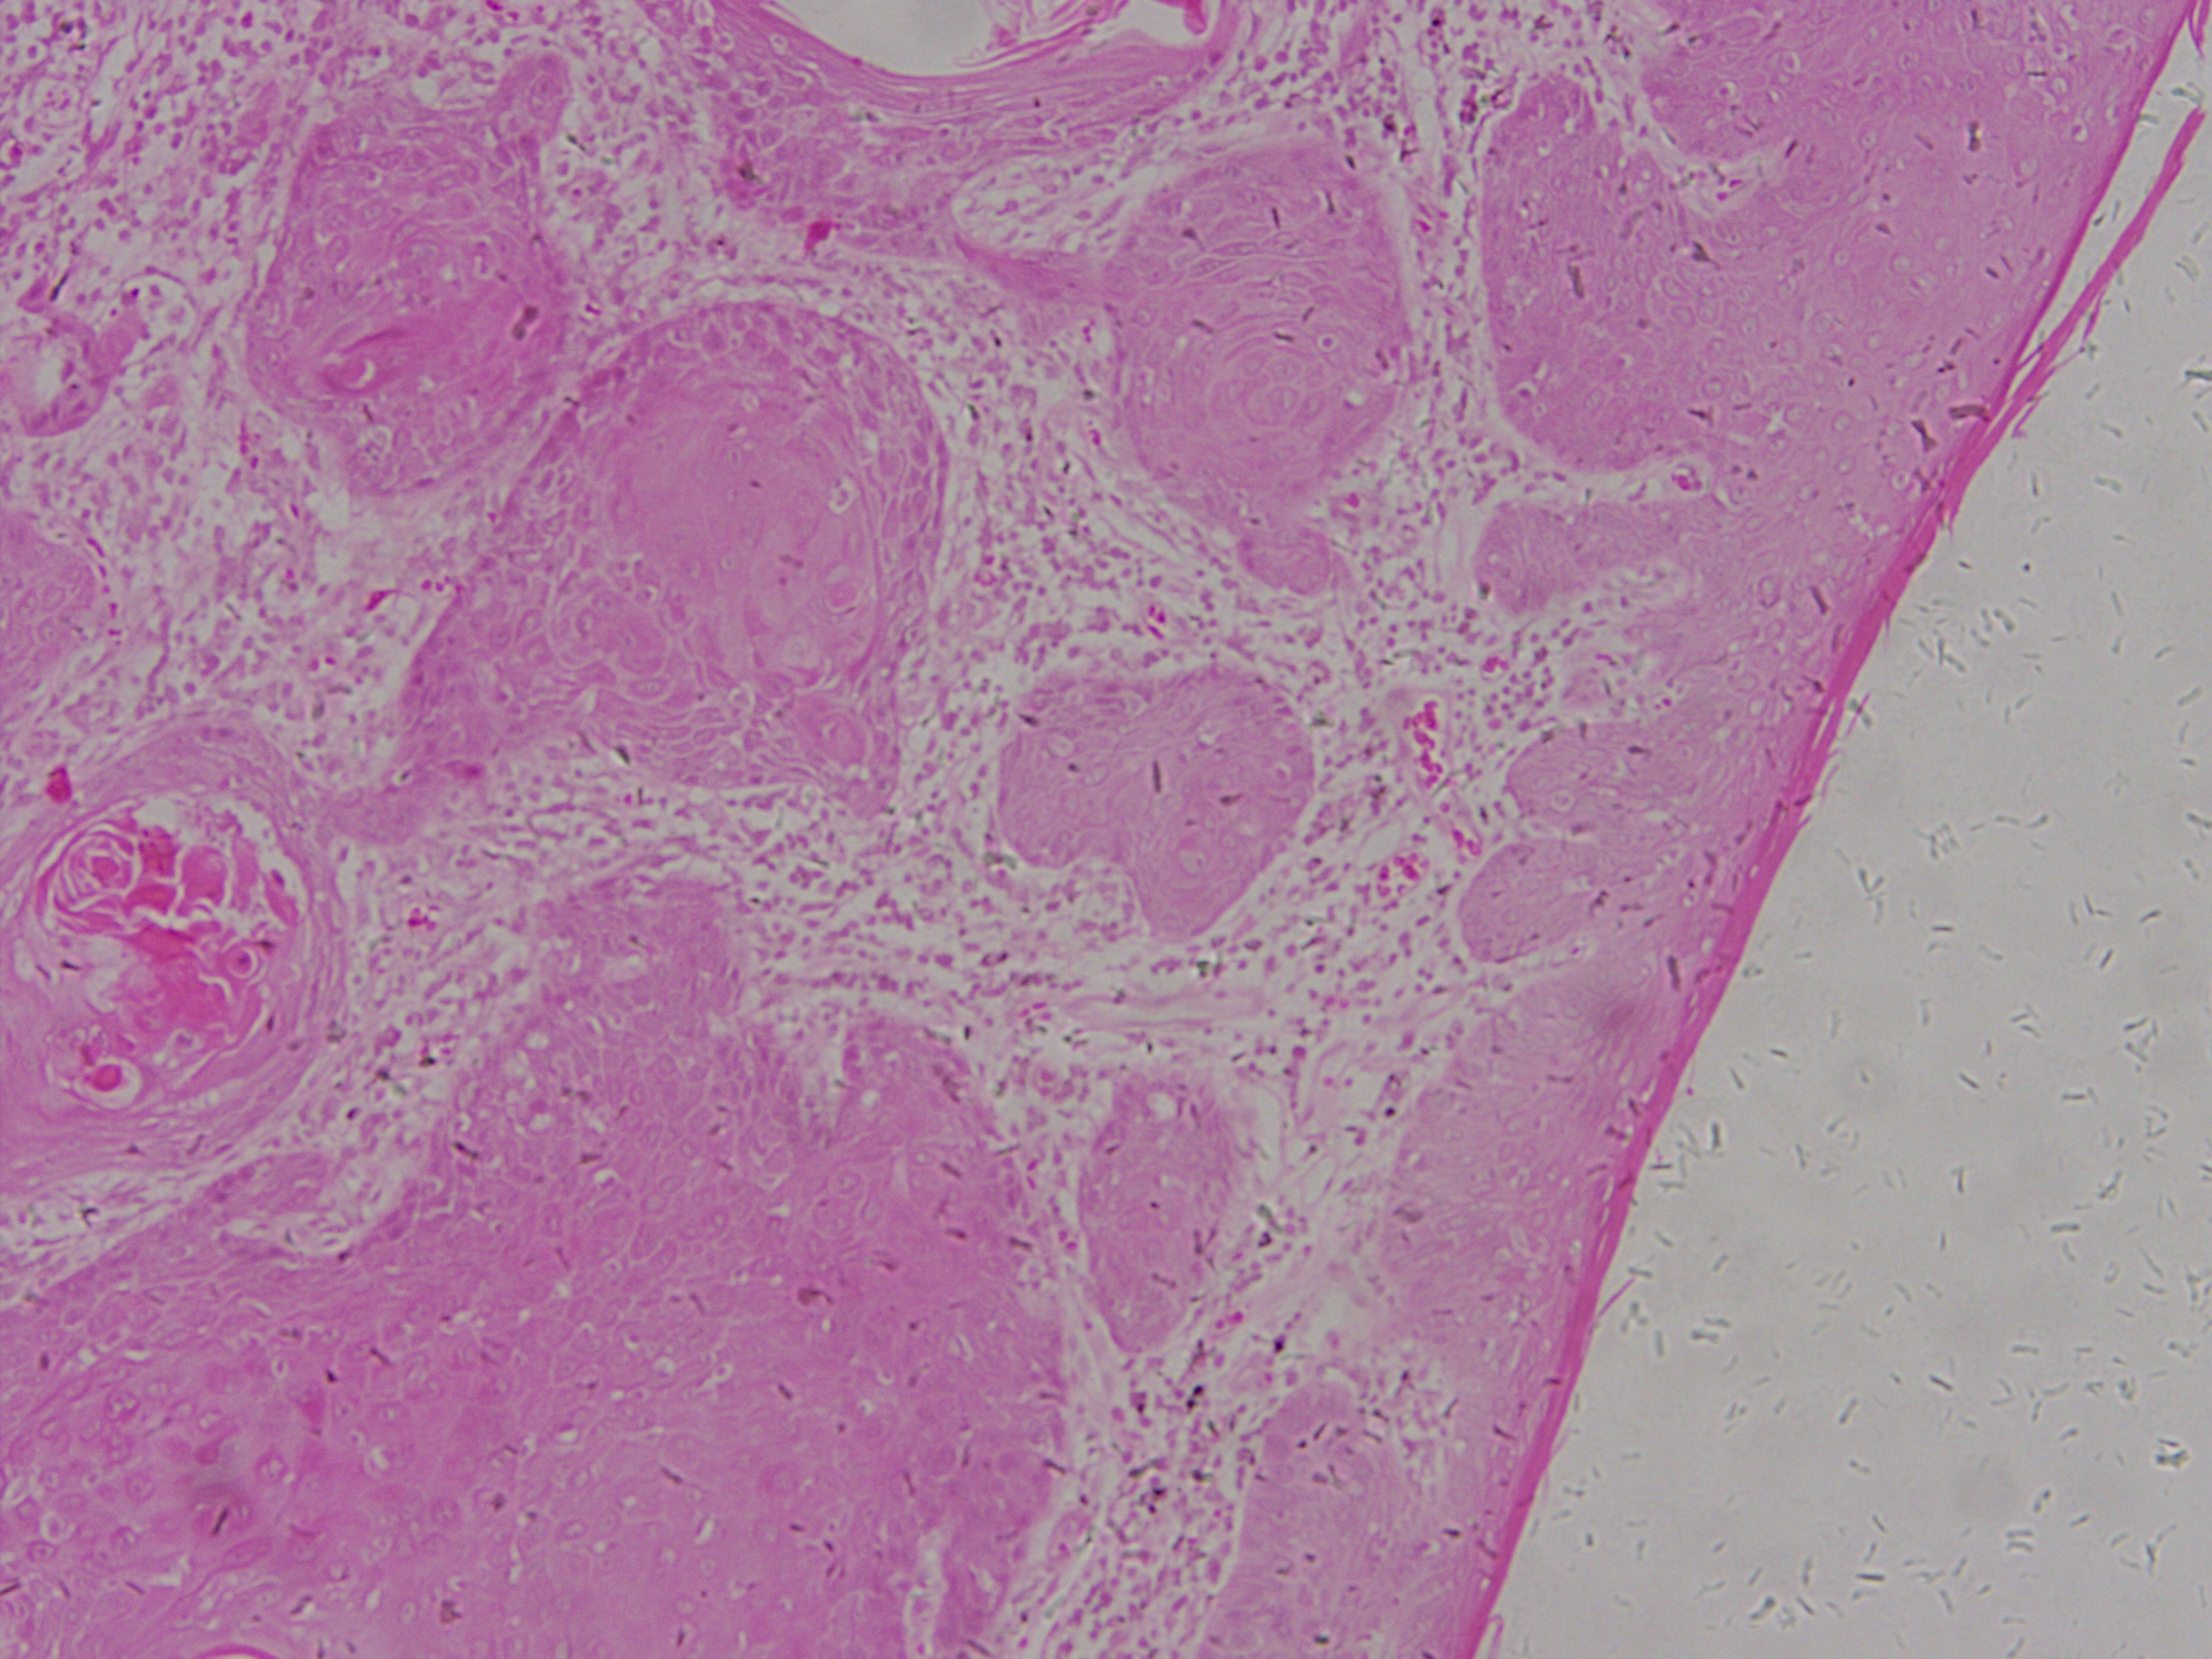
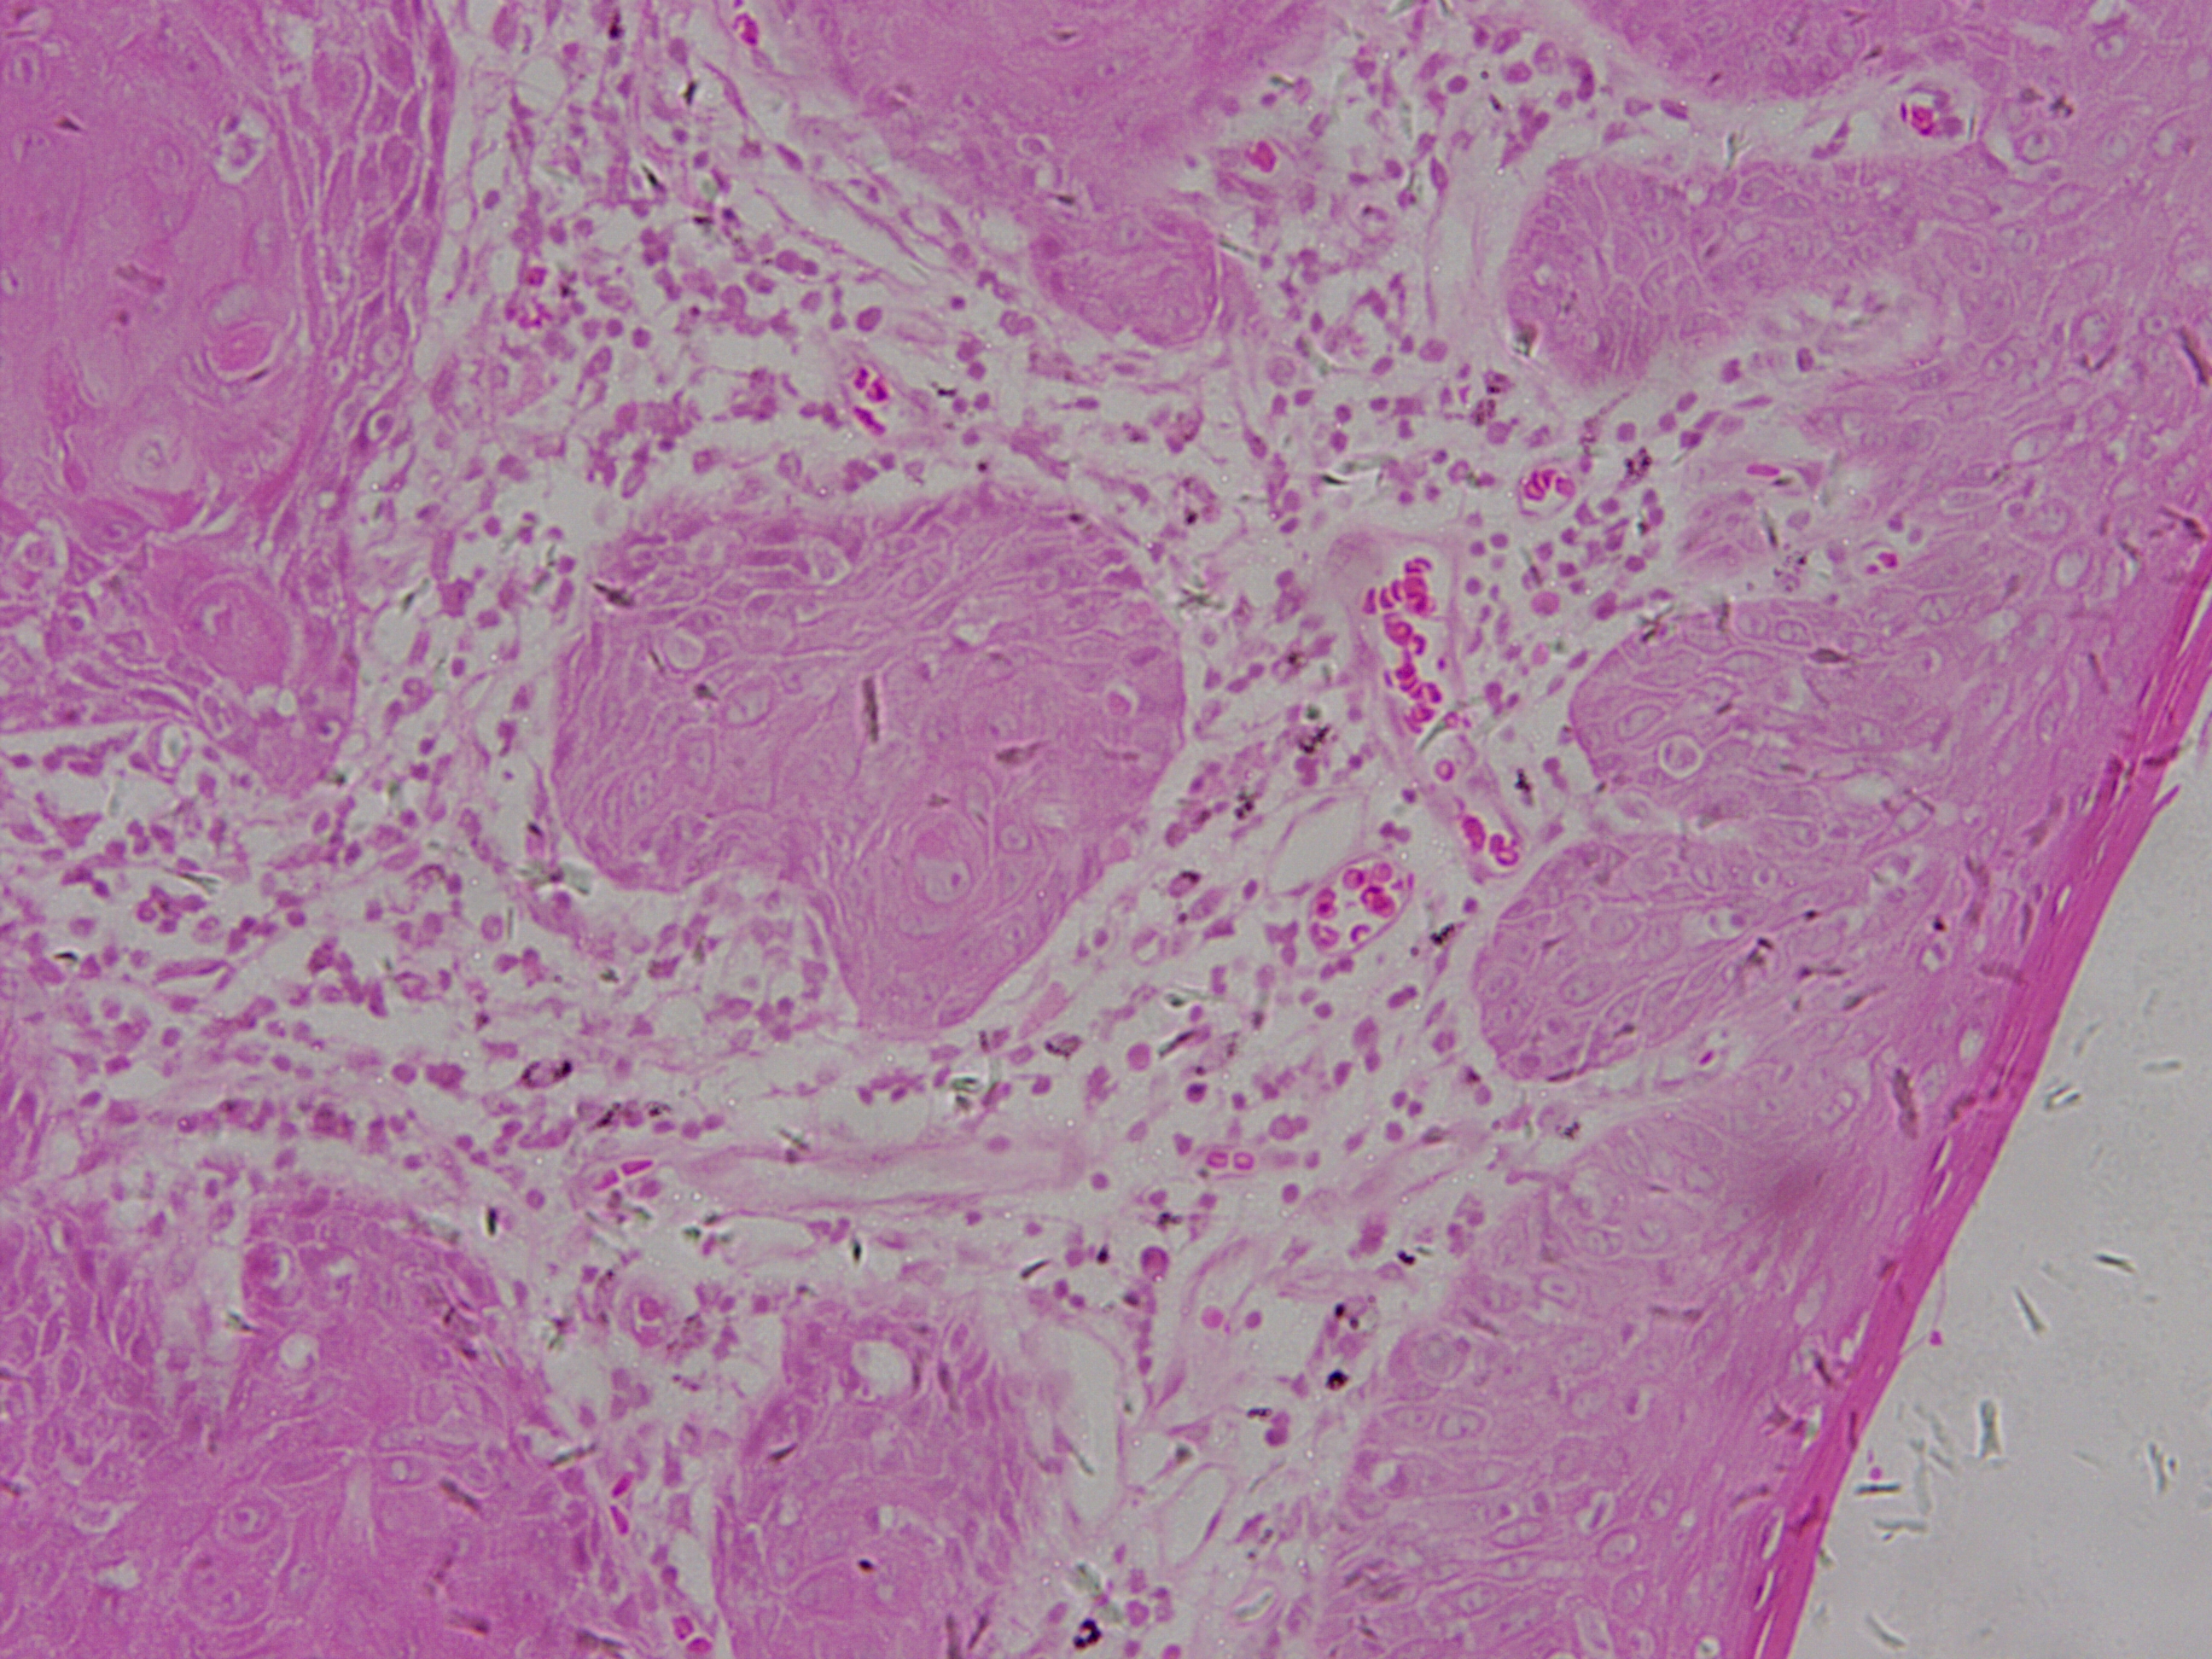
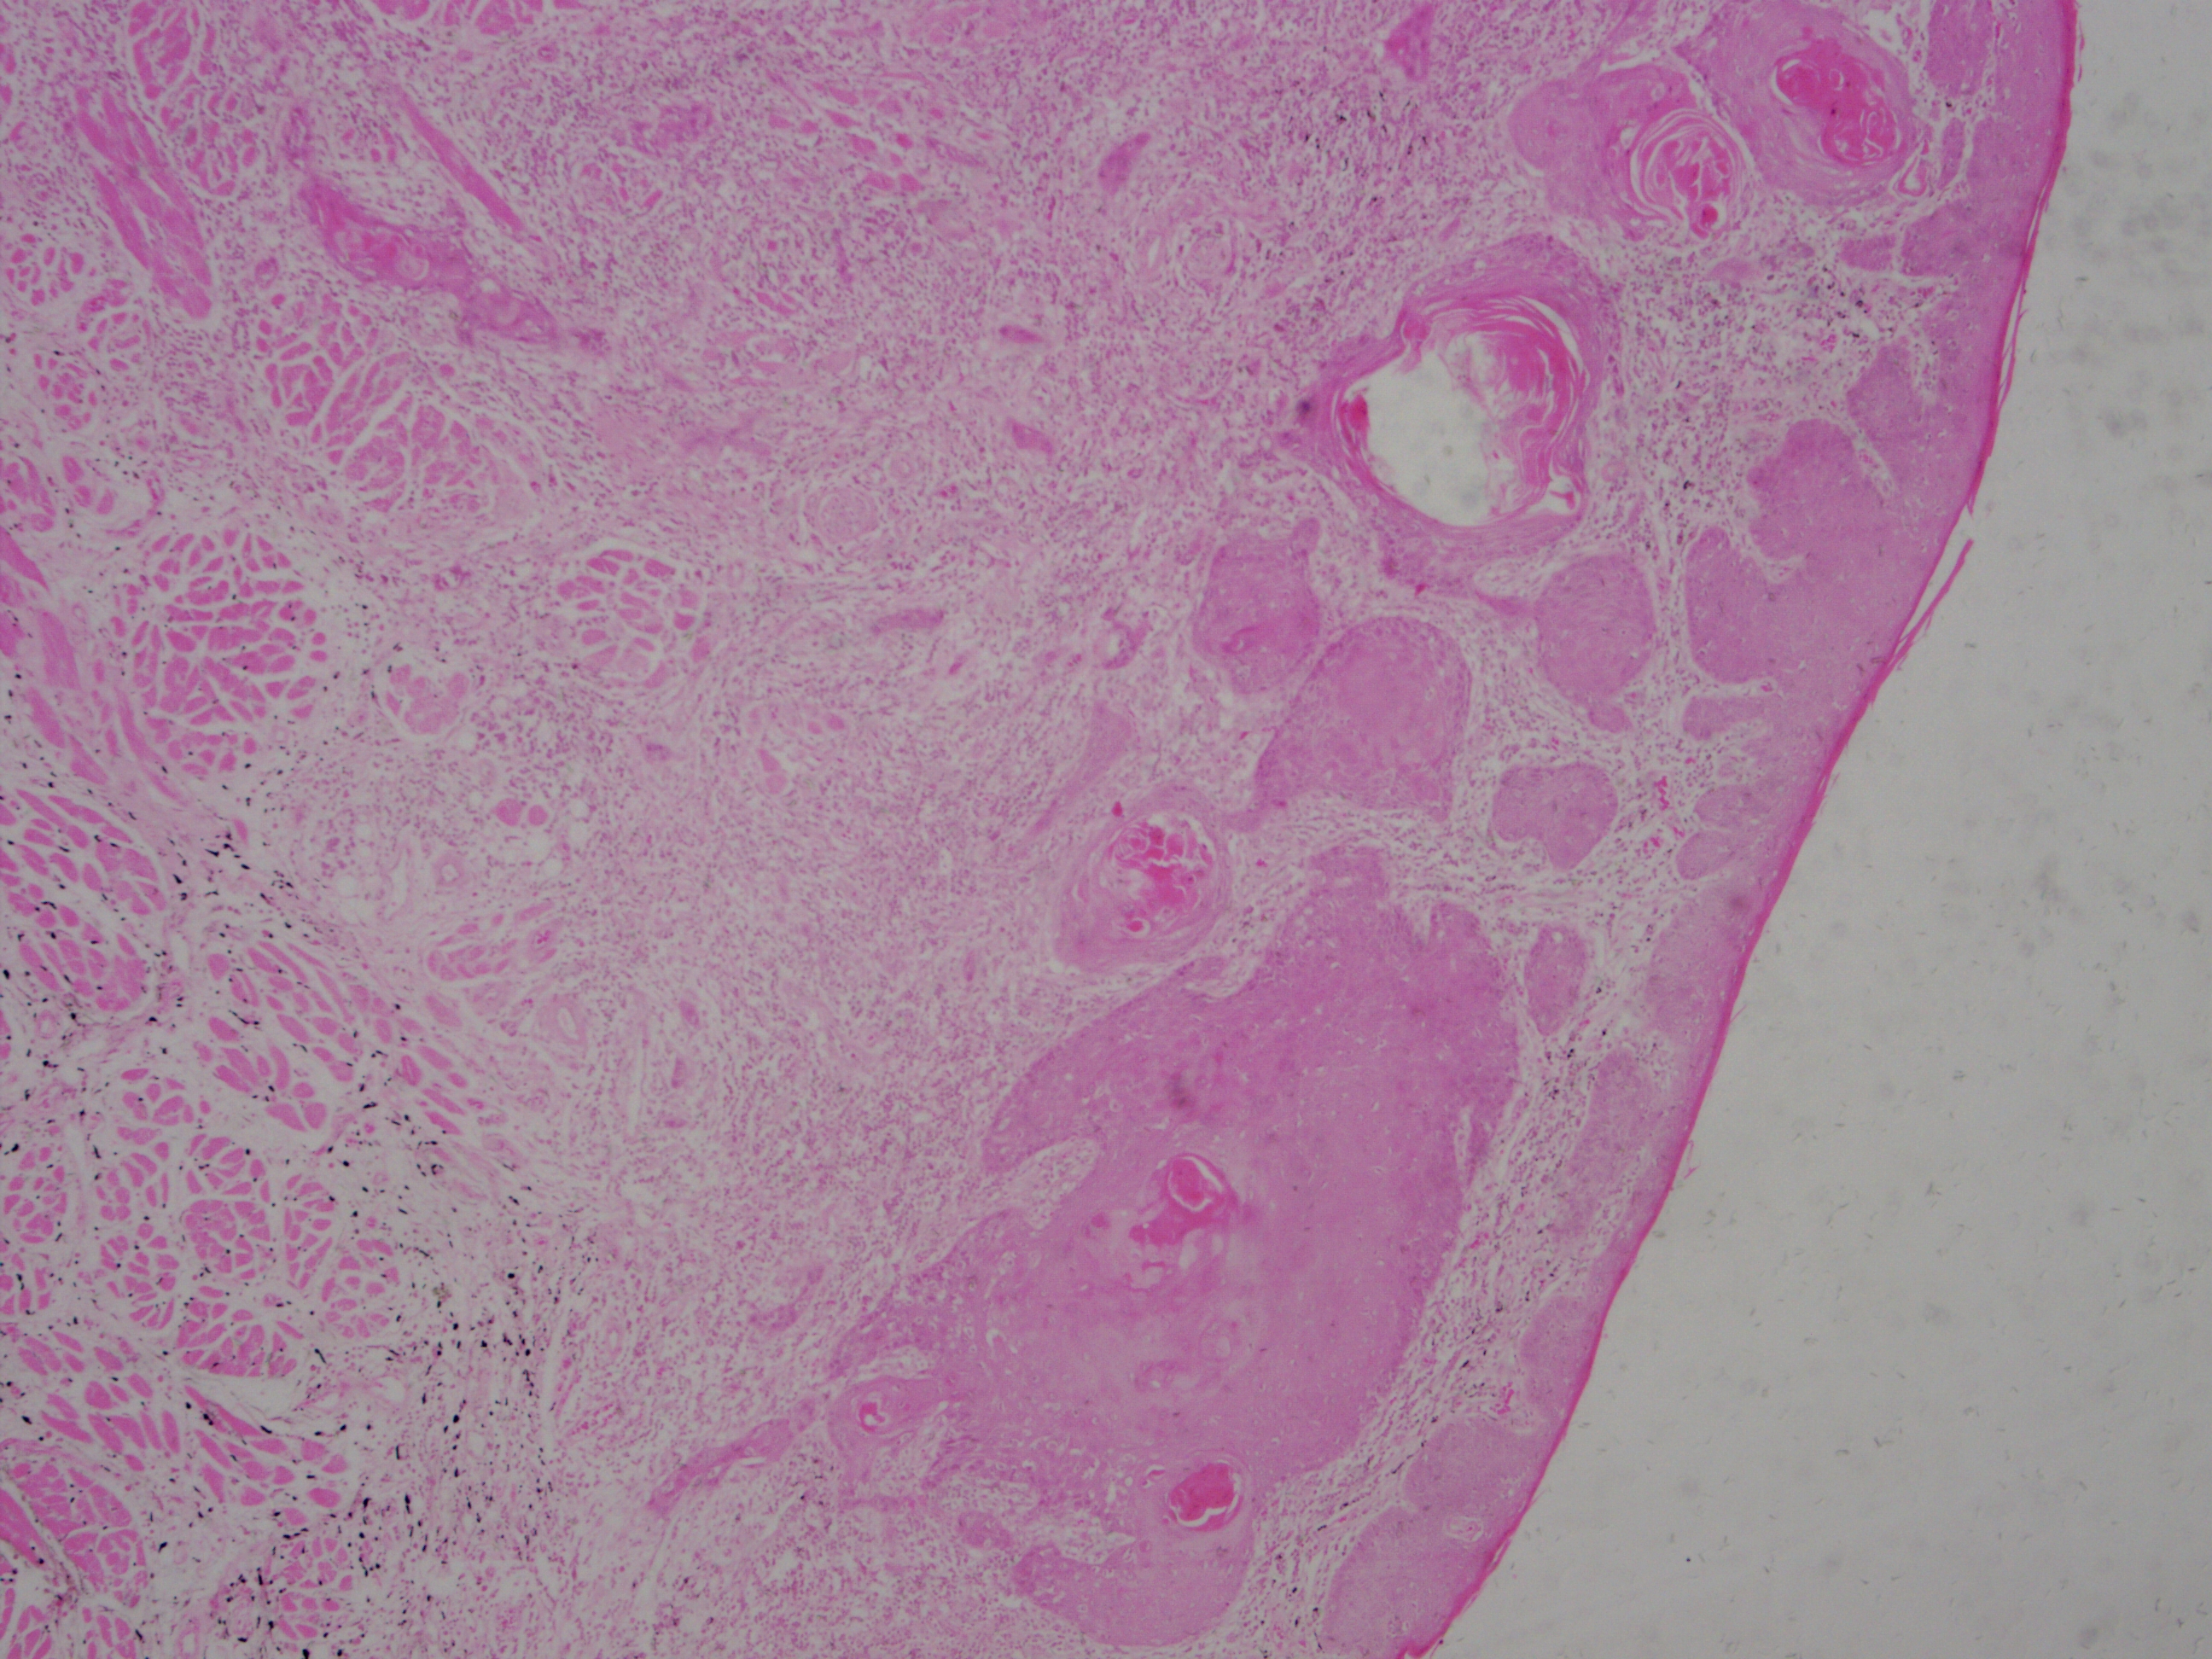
Light microscopy, hematoxylin and eosin stain, tissue from the tongue. In view is the tumor at total magnifications of 100×, 200× and 40×, in that order.
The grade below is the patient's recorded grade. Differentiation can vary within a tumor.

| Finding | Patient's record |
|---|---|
| Diagnosis | oral squamous cell carcinoma |
| Tumor differentiation | well differentiated |